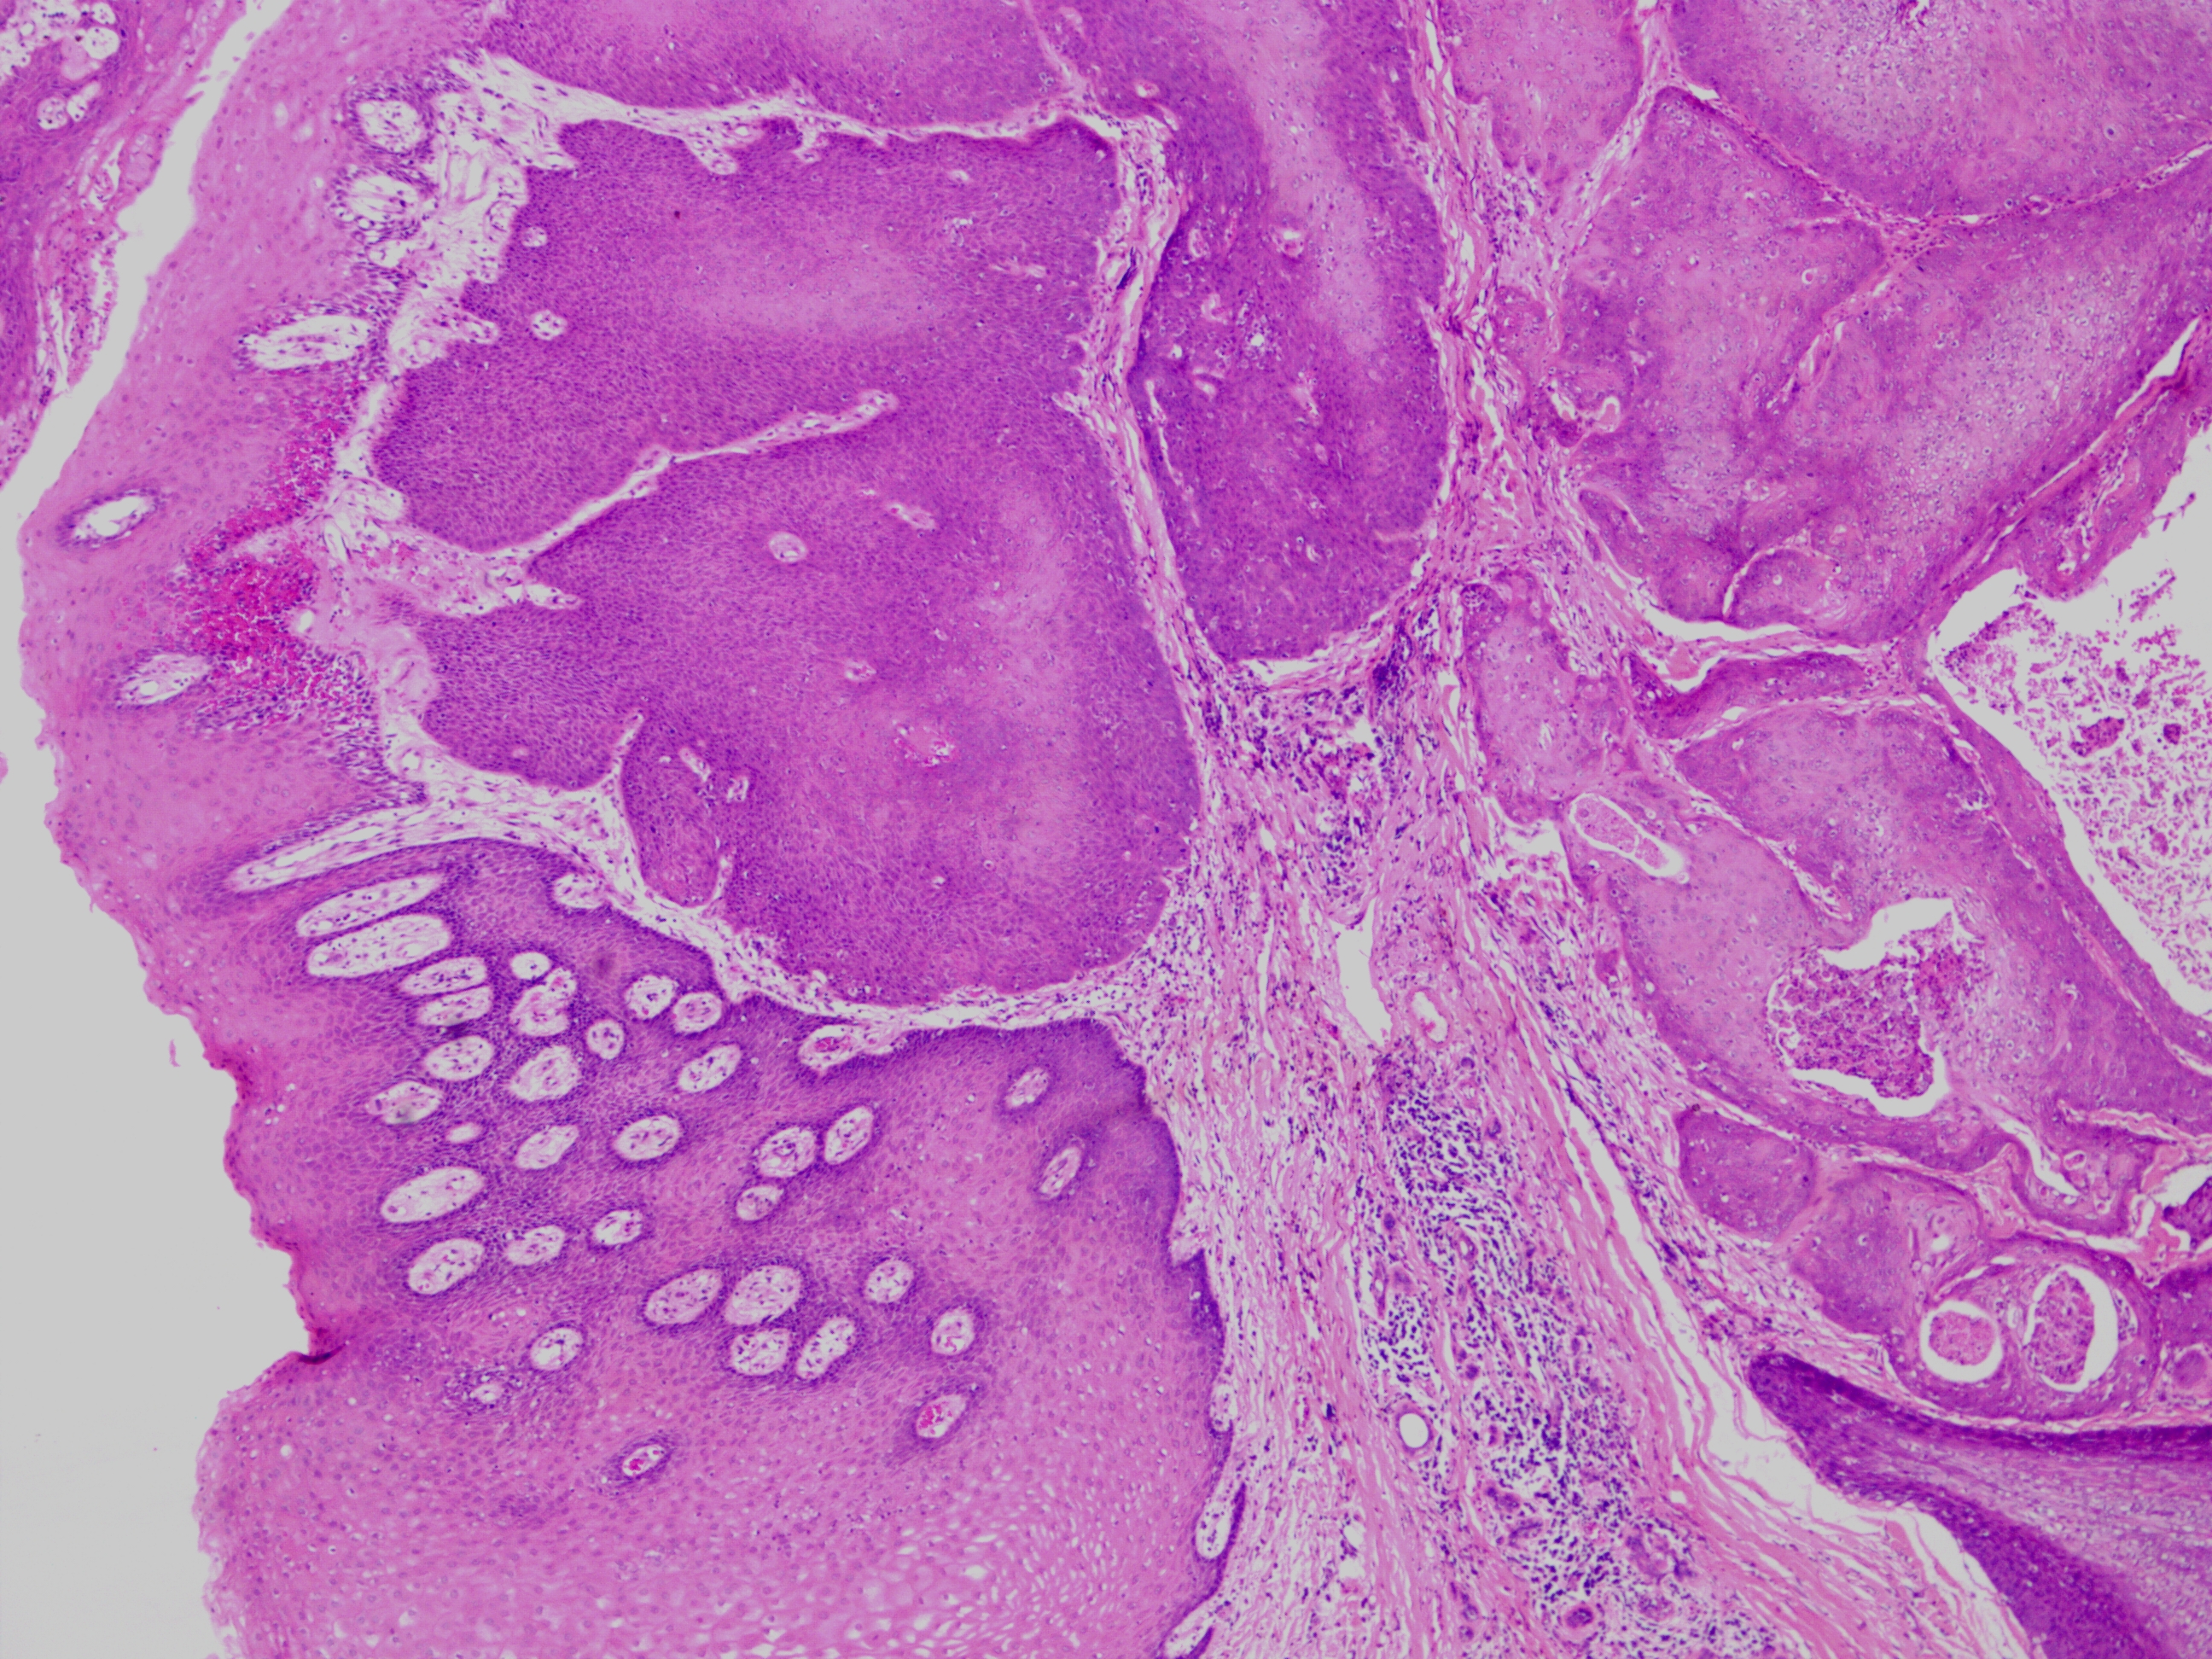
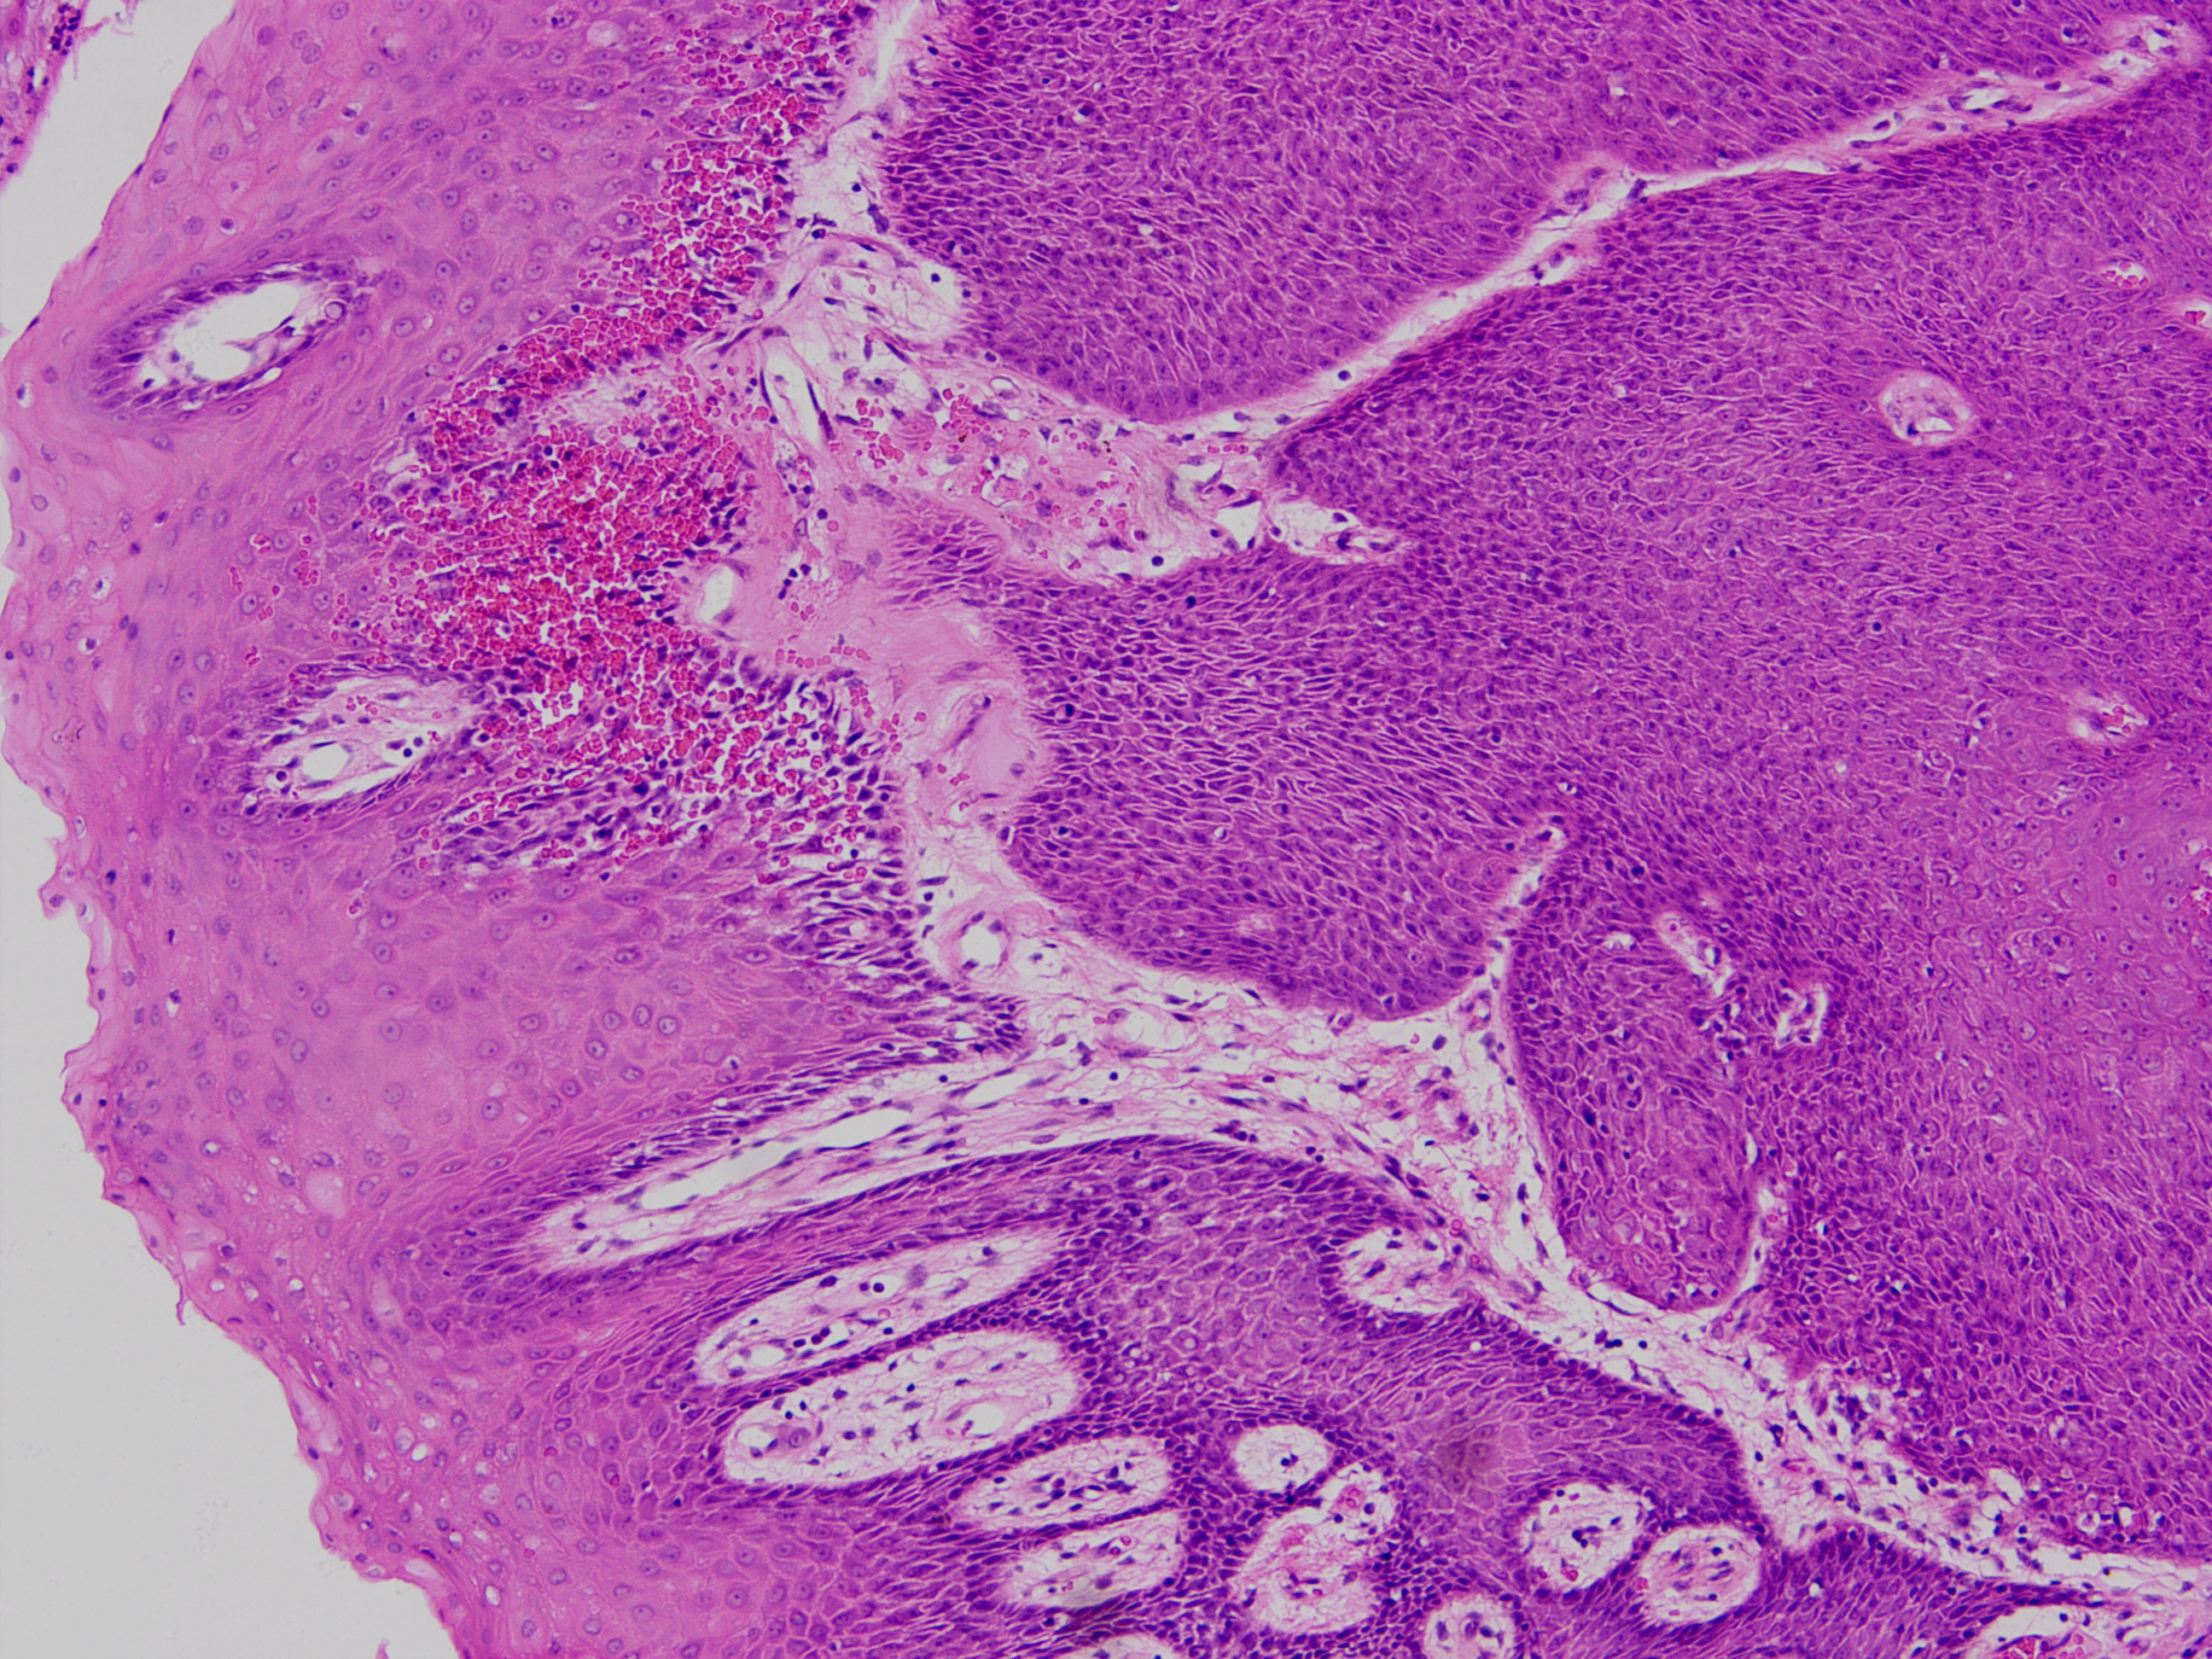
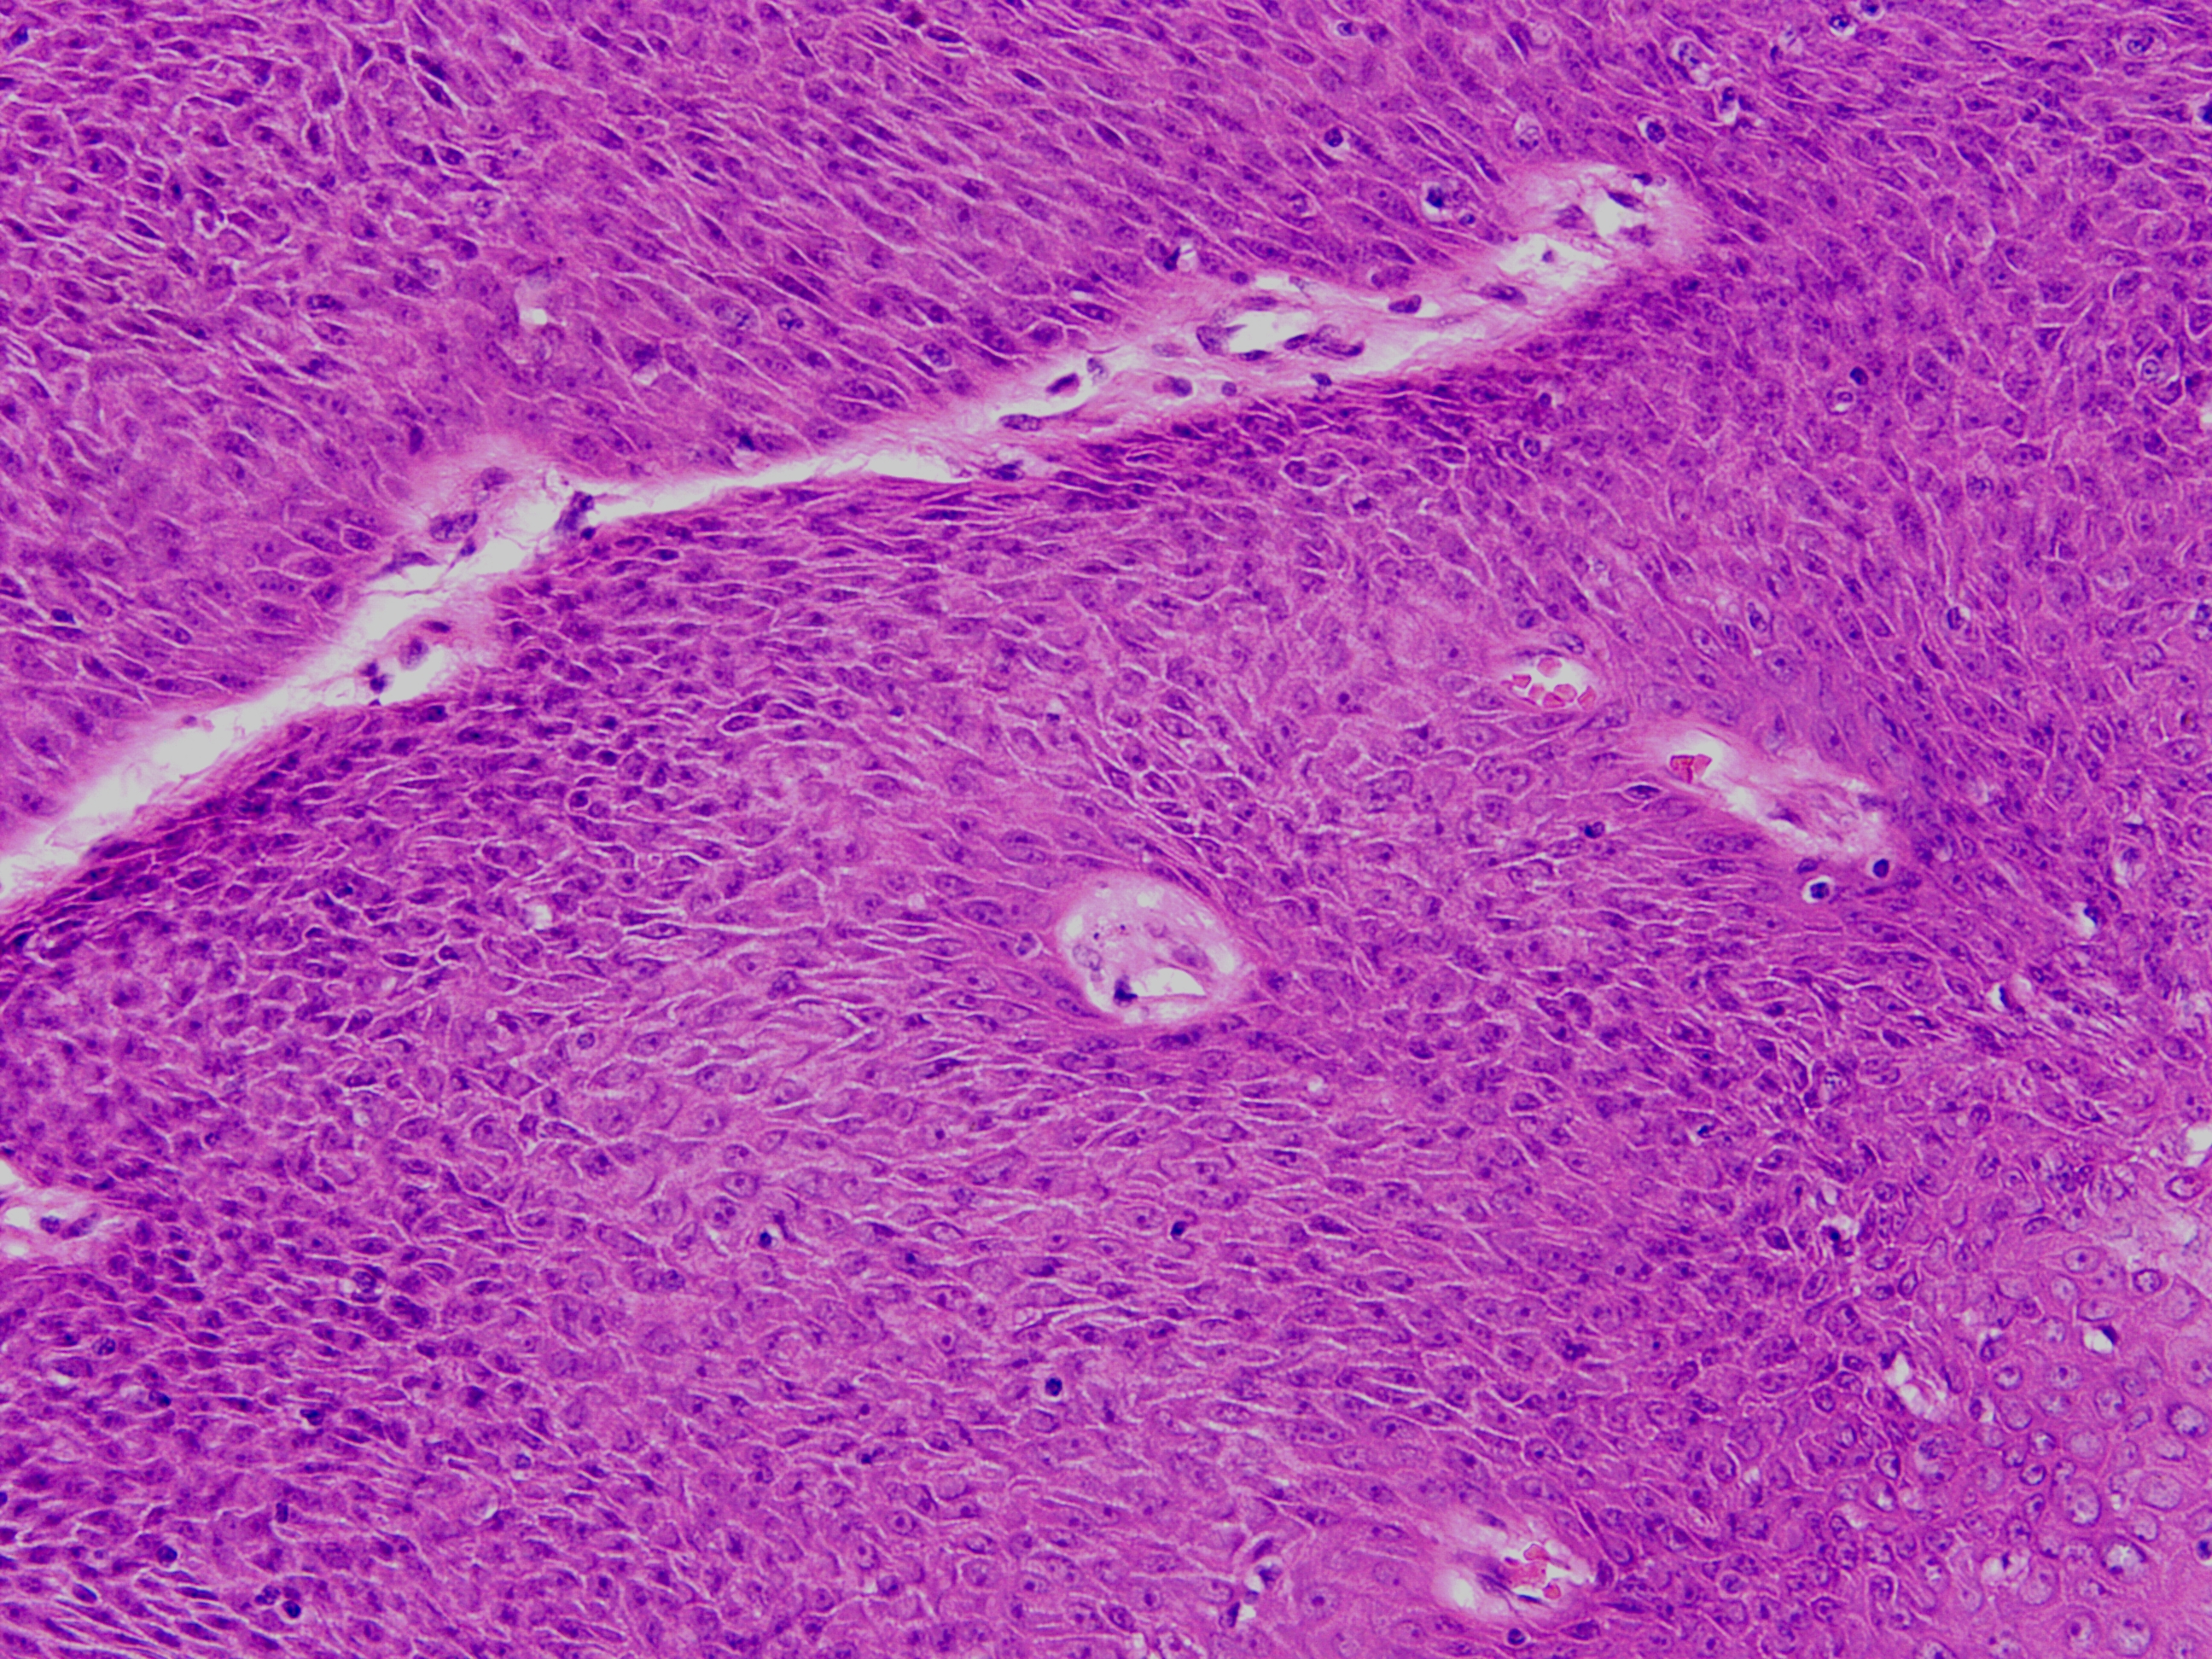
Paraffin section from the gingiva or jaw, H&E: three microscope photos from the tumor with objectives of 4×, 10× and 20×, in that order.
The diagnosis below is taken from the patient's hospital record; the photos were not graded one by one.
Diagnosis: squamous cell carcinoma
Histologic grade: moderately differentiated